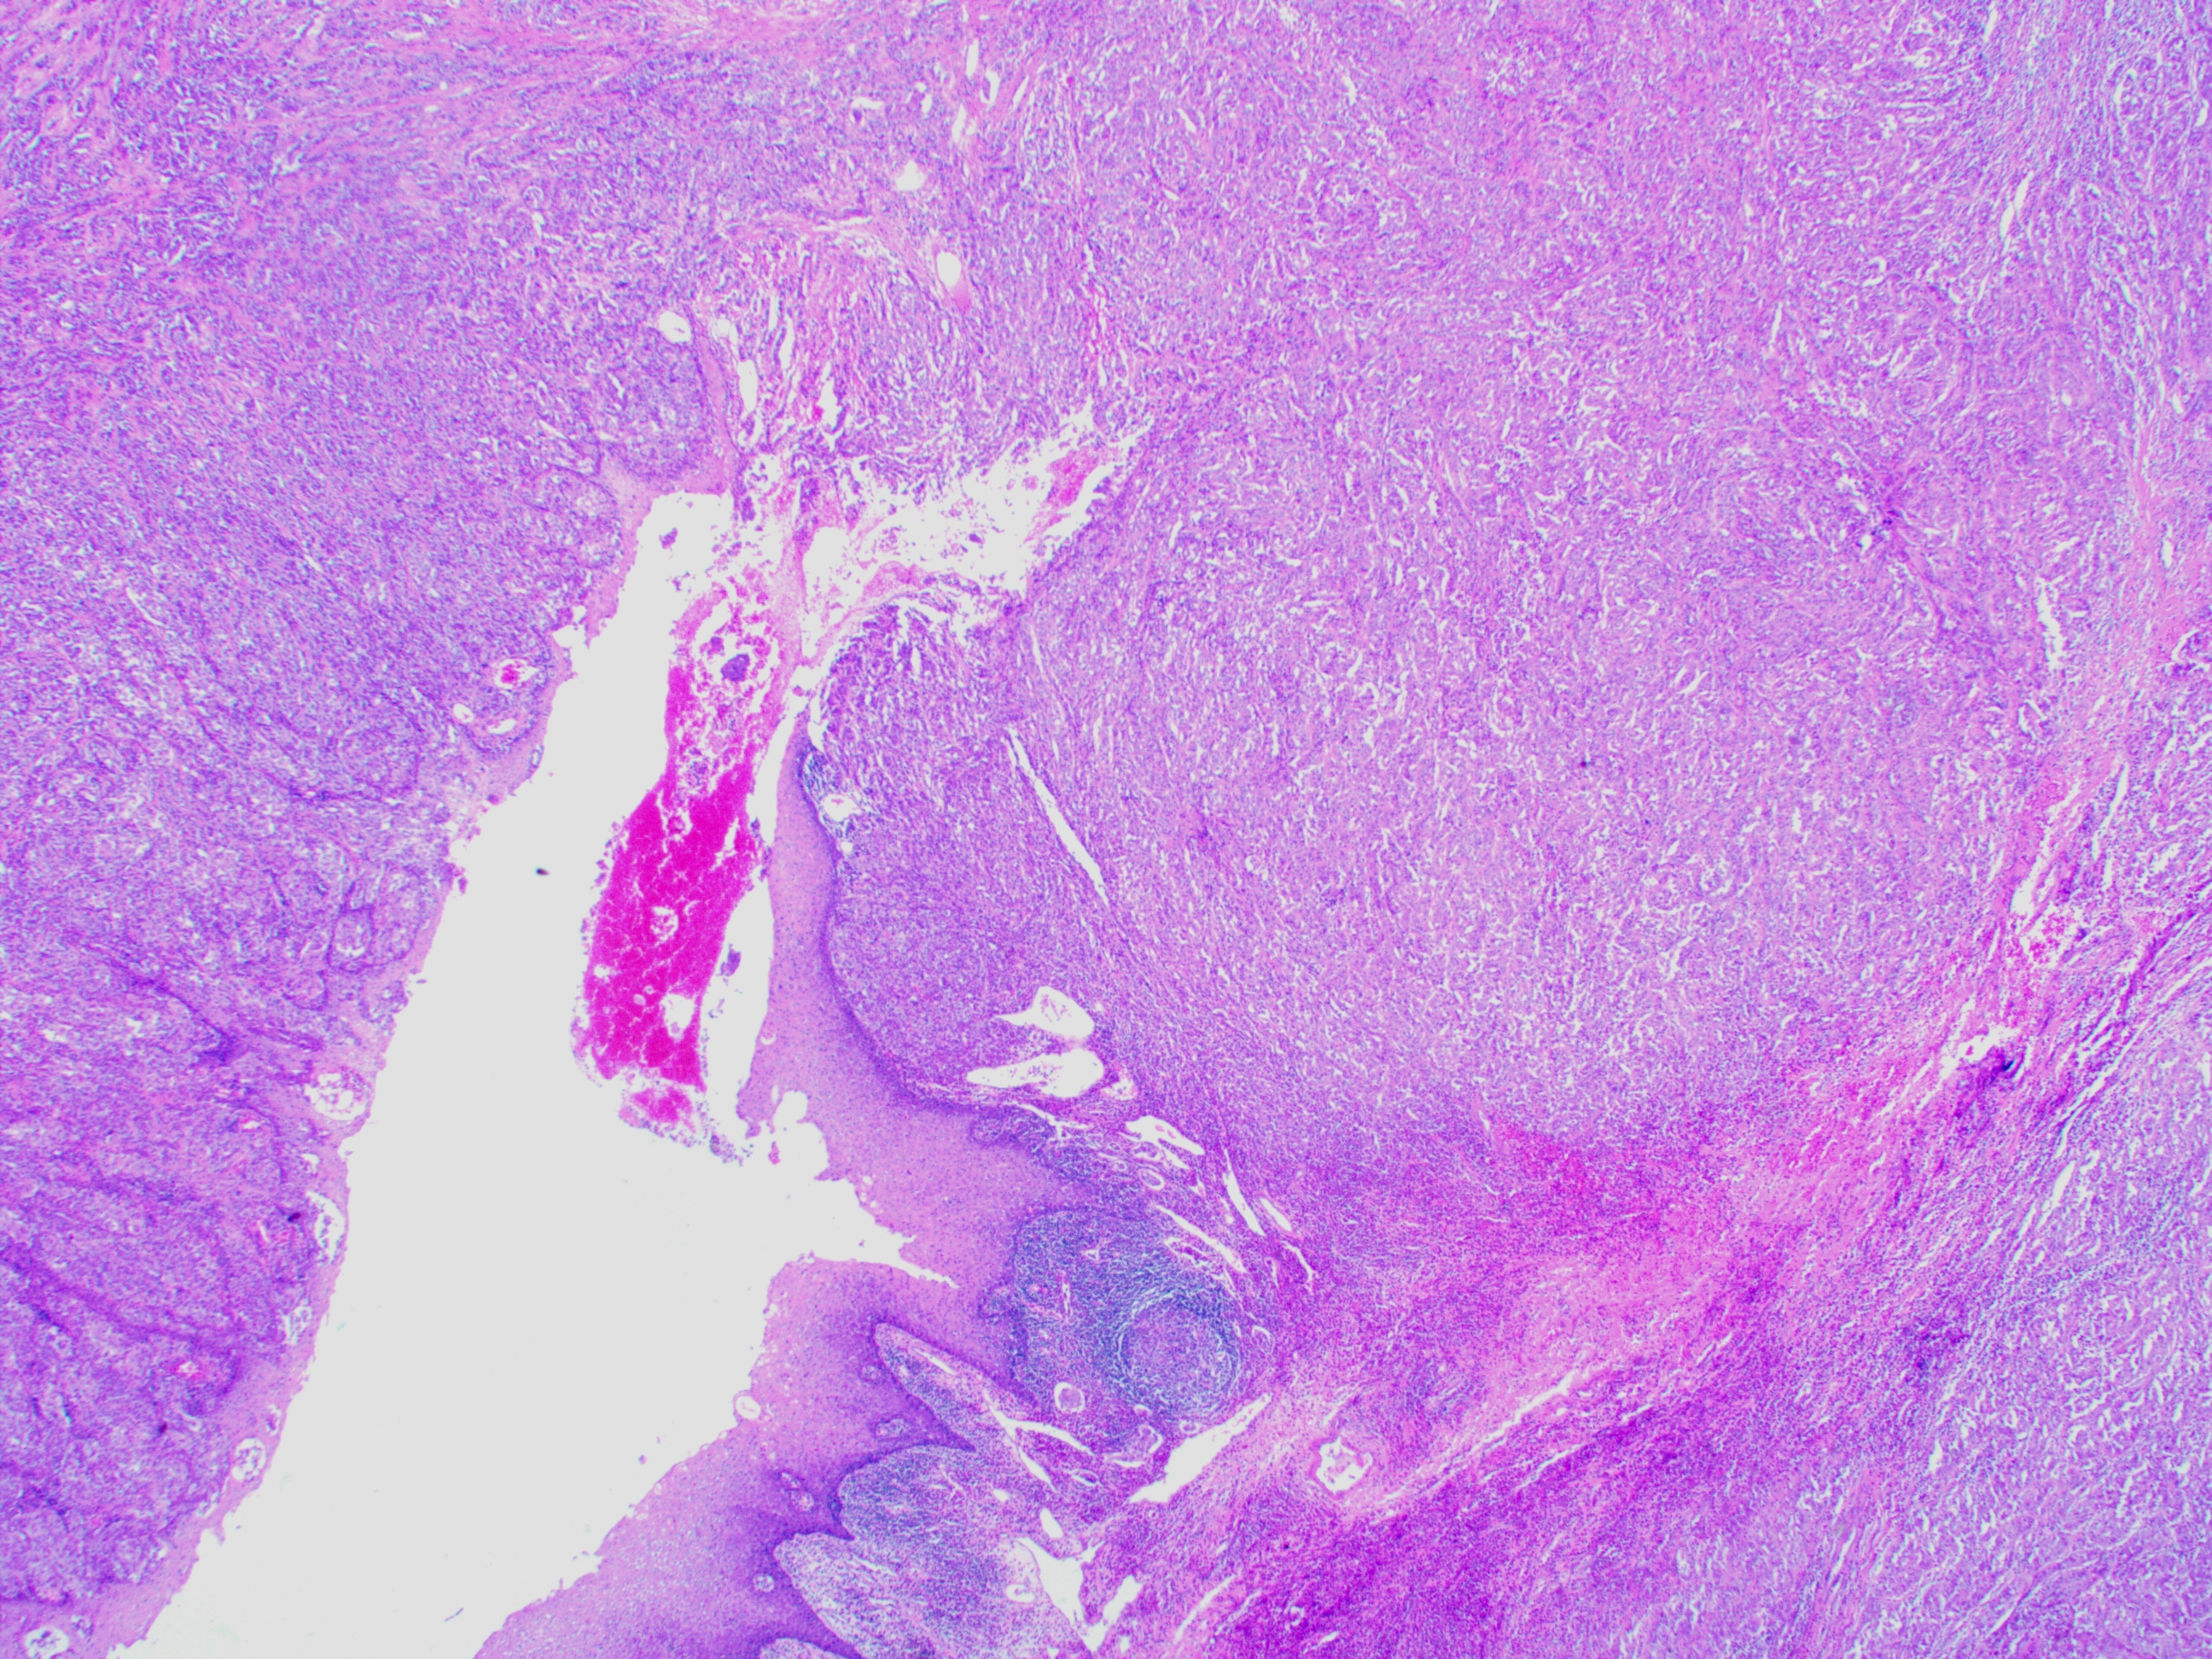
Above: original magnification x20.
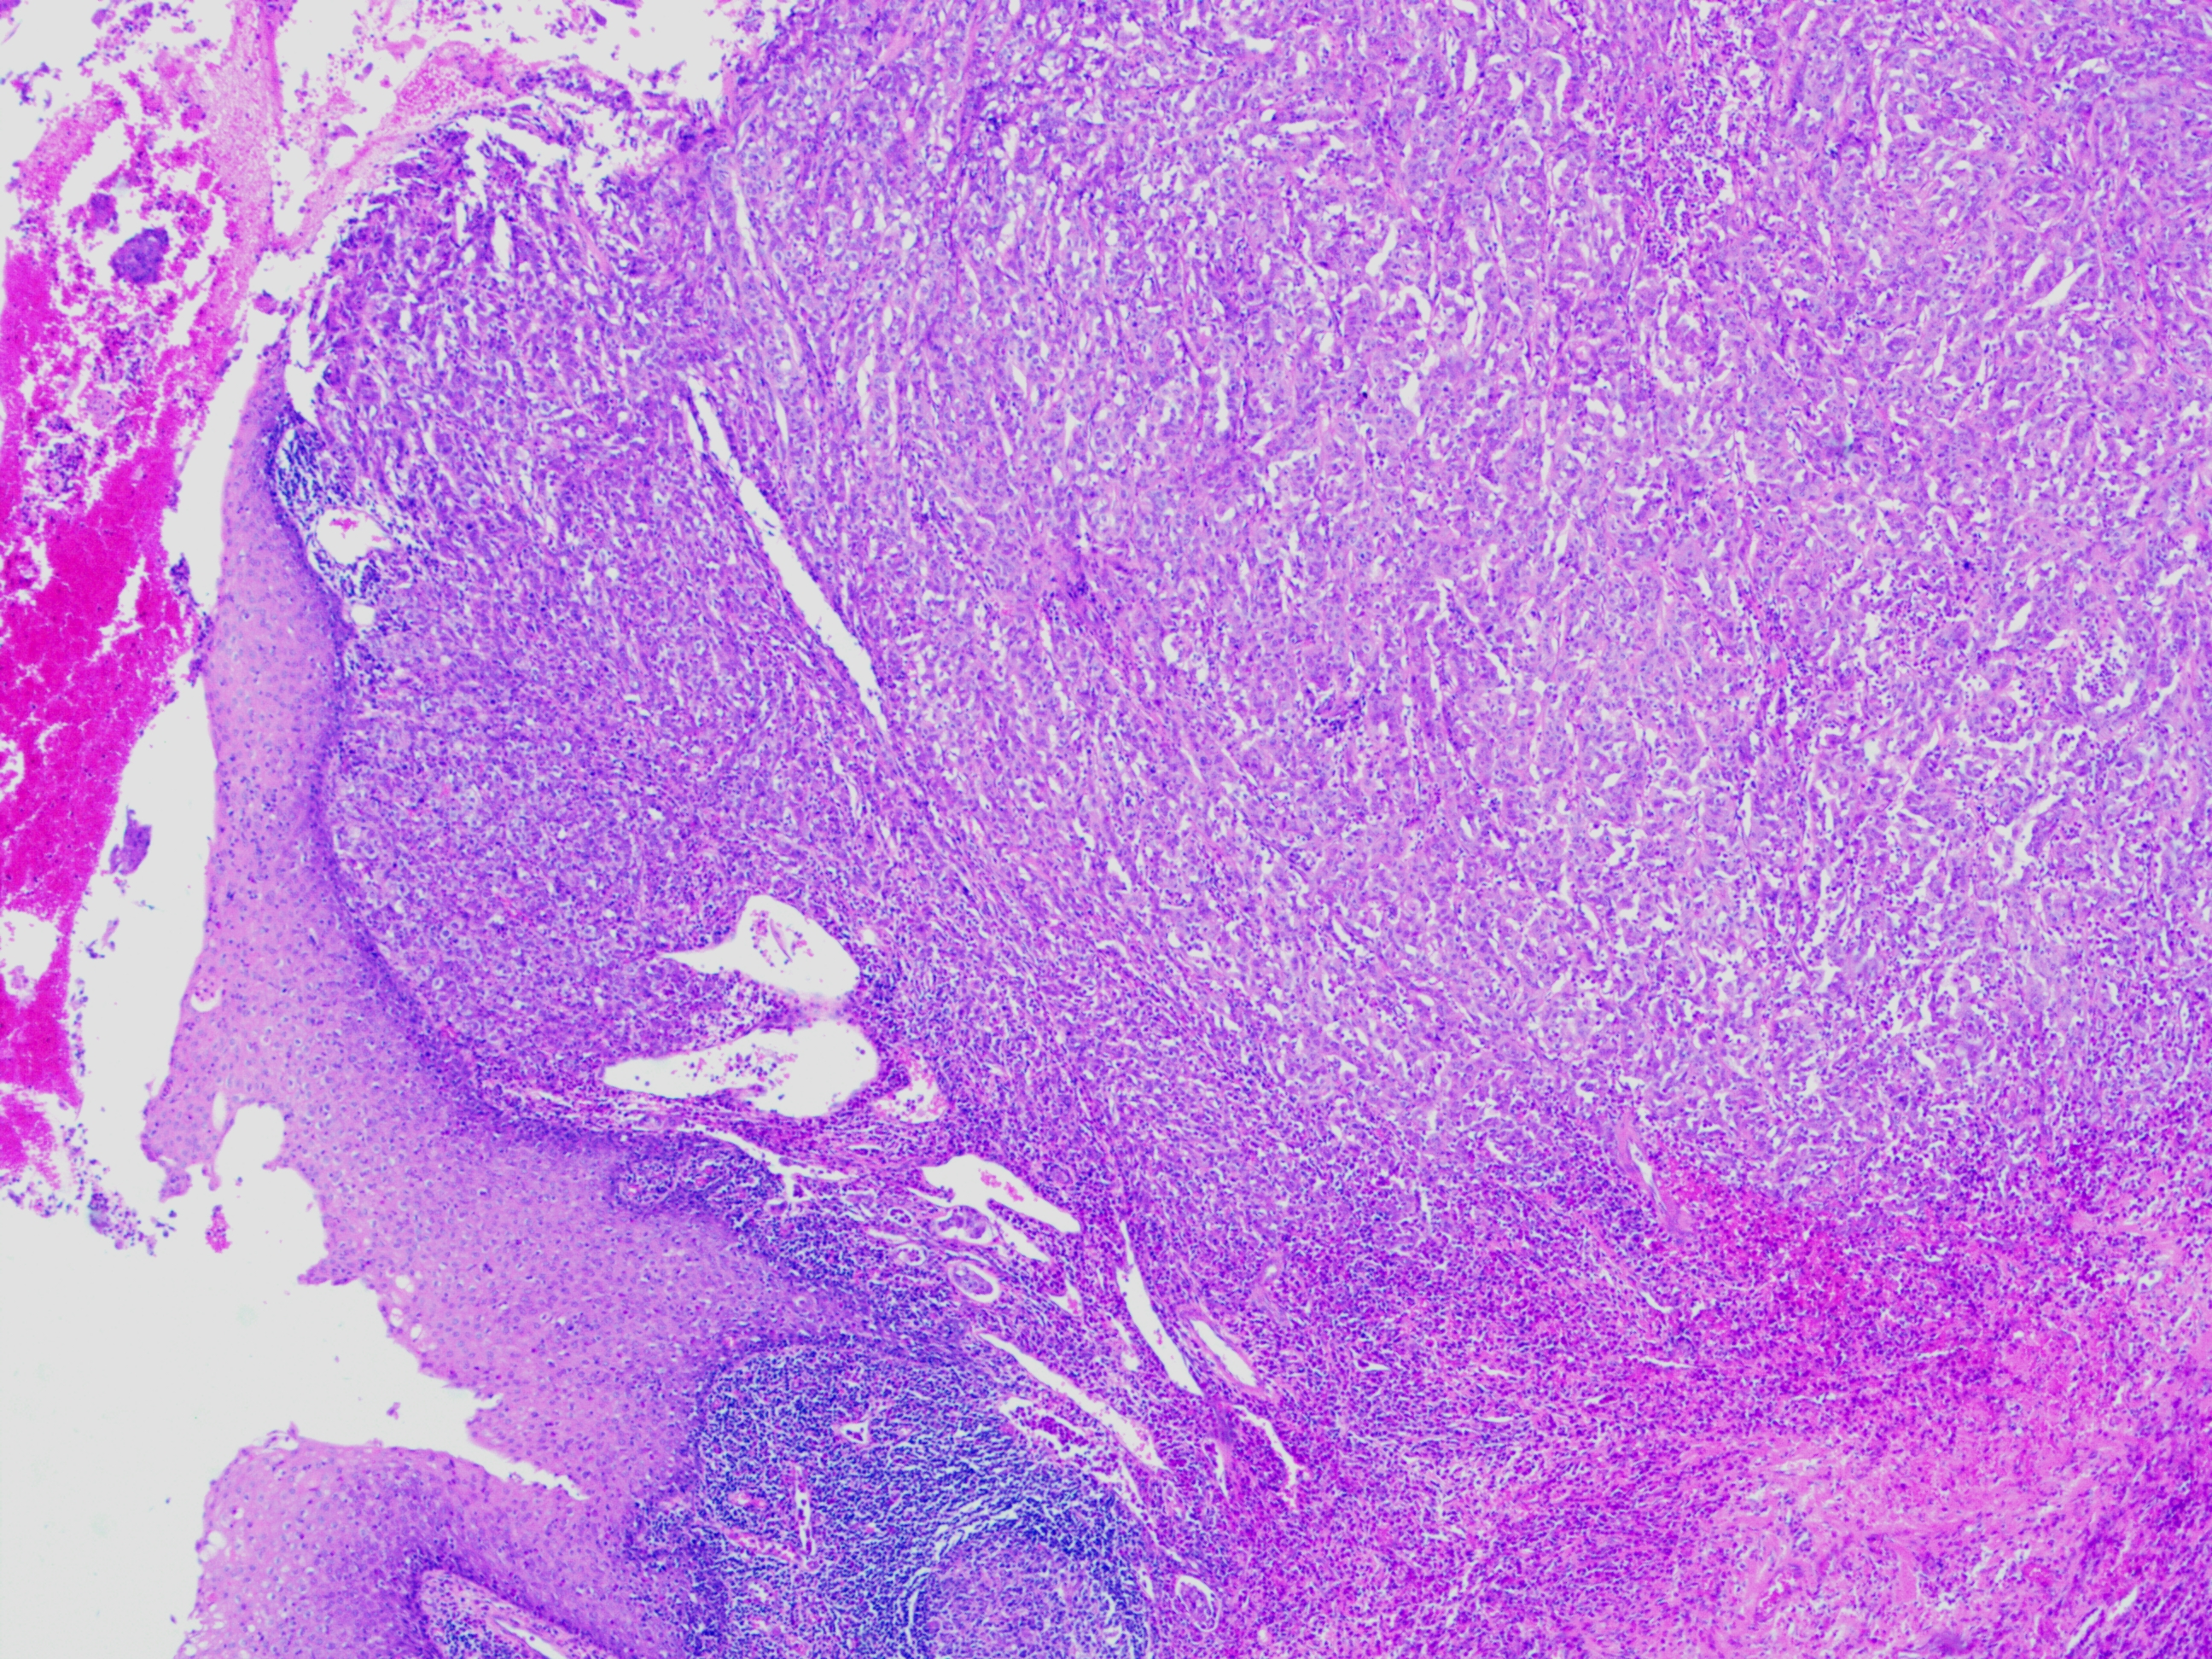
Above: original magnification x40.
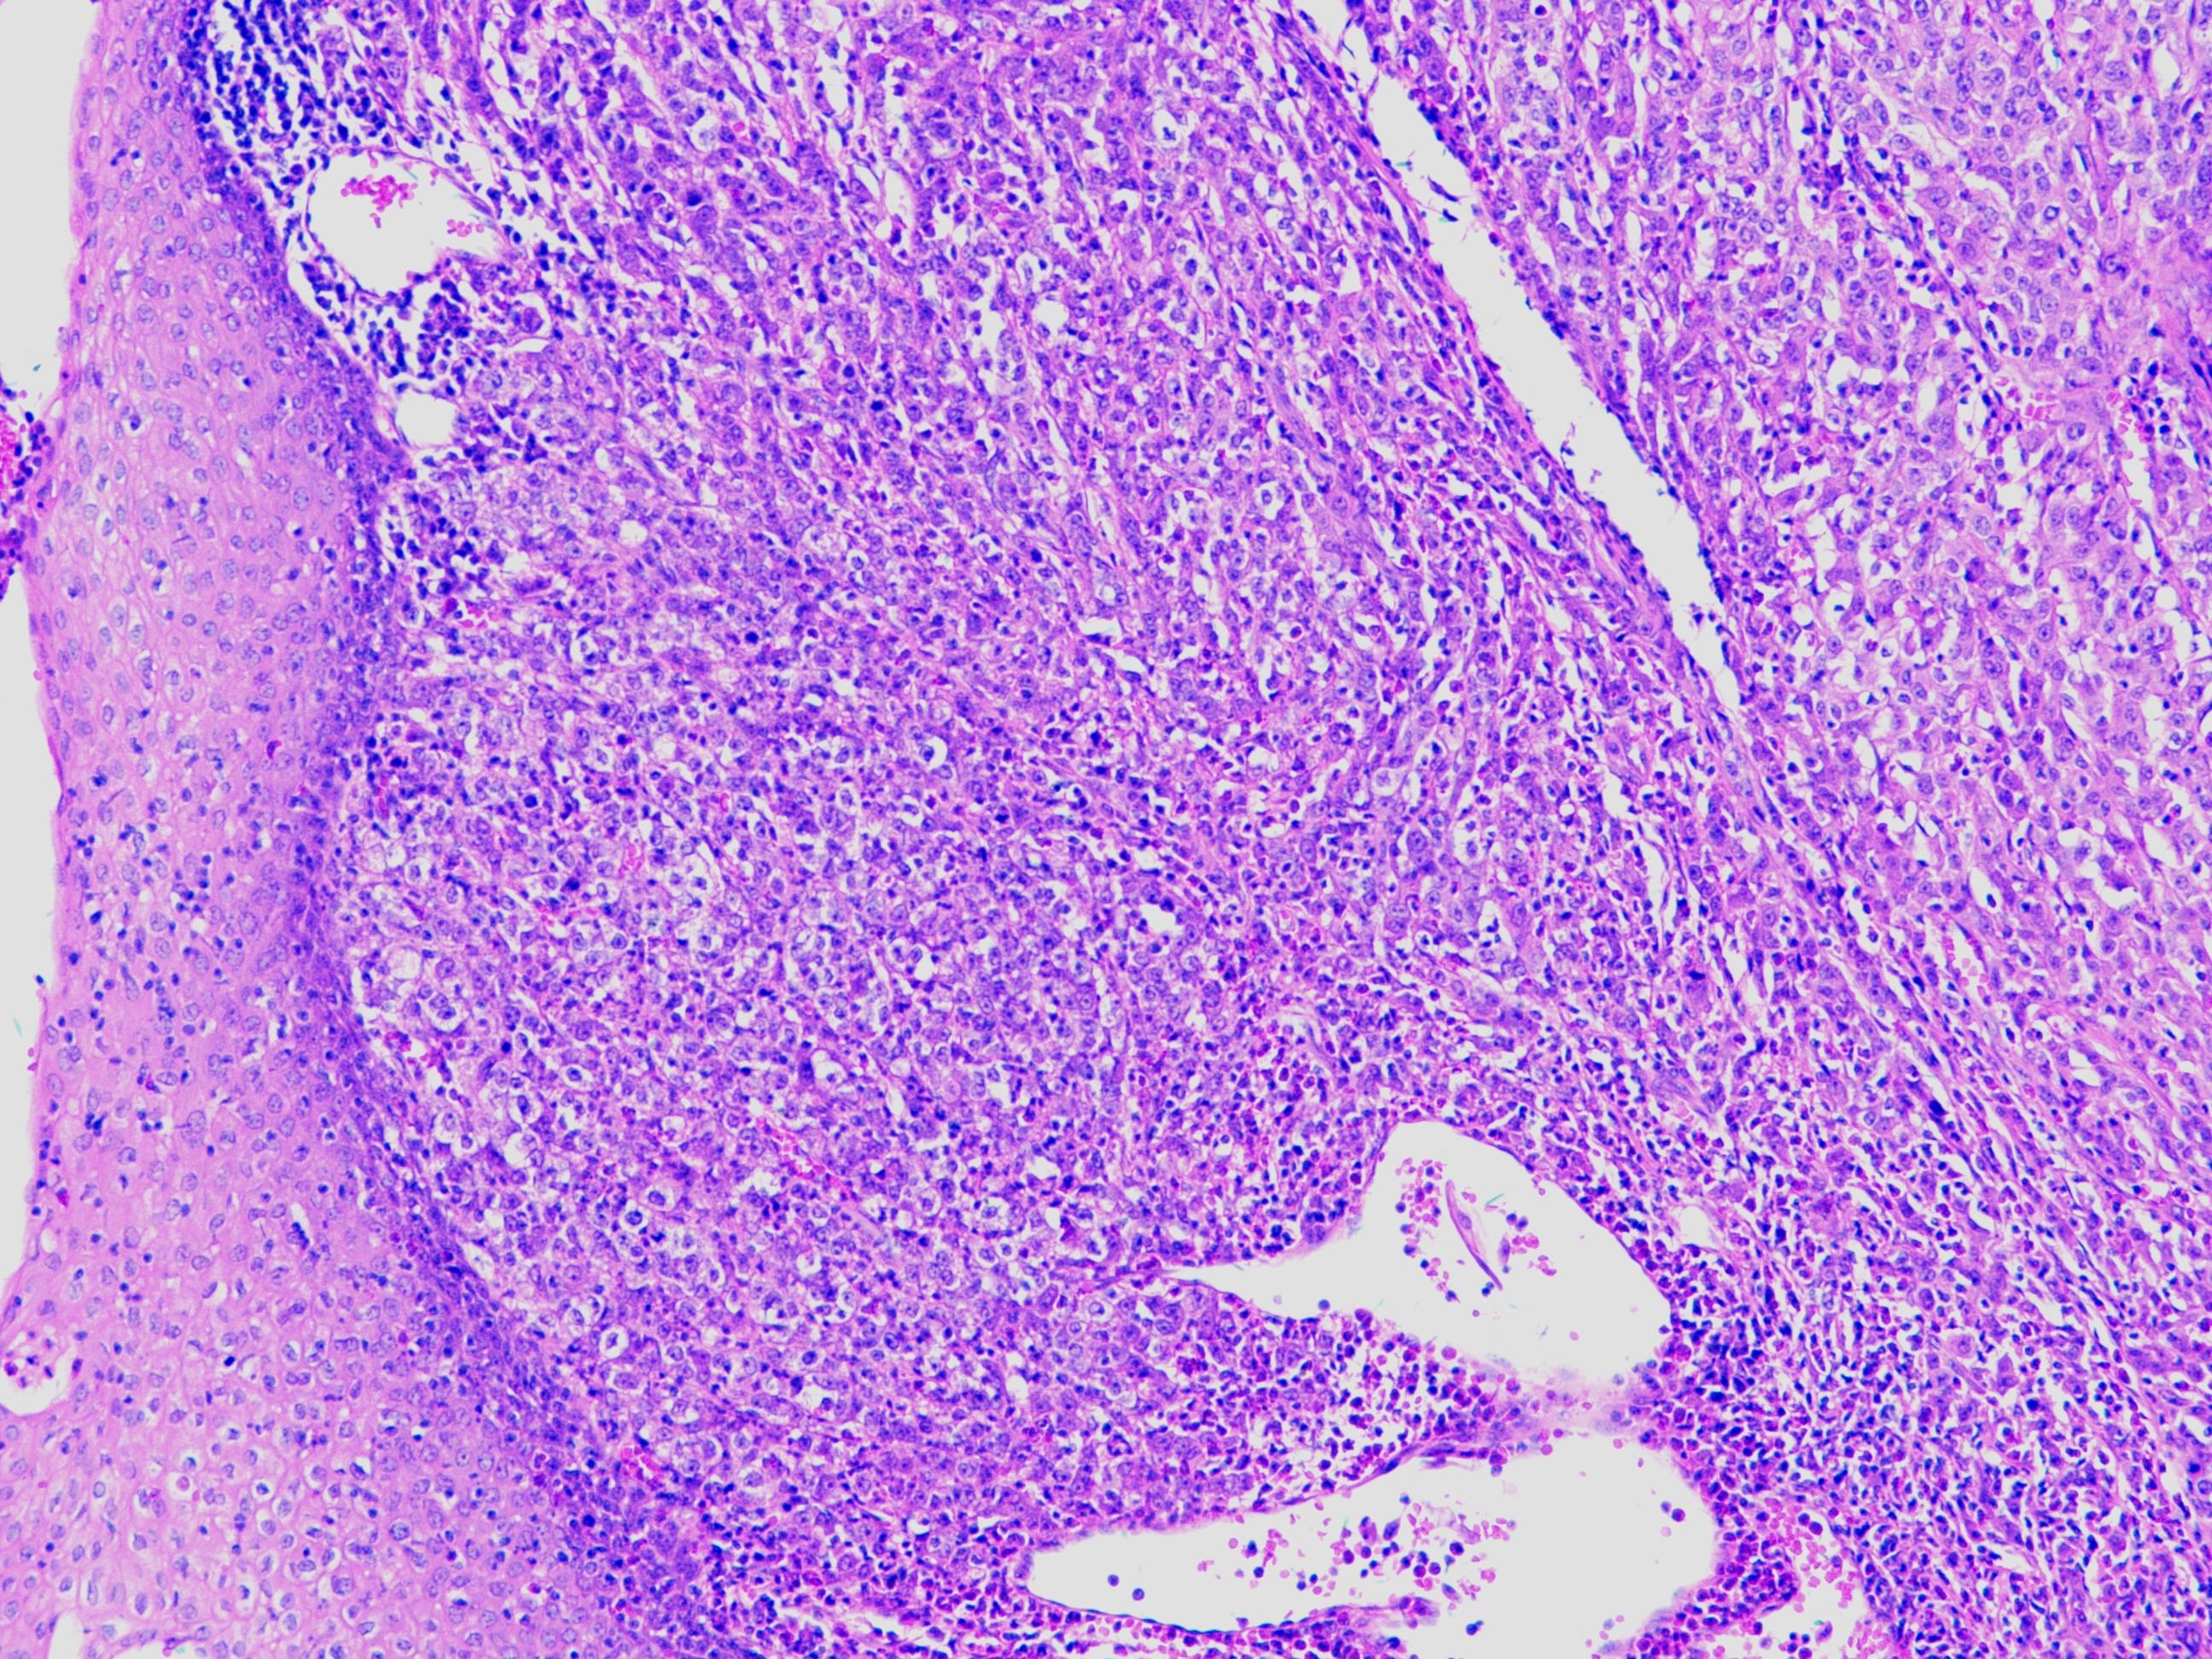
Above: original magnification x100.
H&E section from the gingiva or jaw showing the lesion.
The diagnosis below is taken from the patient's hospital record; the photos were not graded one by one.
Diagnosis: oral squamous cell carcinoma
Tumor differentiation: poorly differentiated